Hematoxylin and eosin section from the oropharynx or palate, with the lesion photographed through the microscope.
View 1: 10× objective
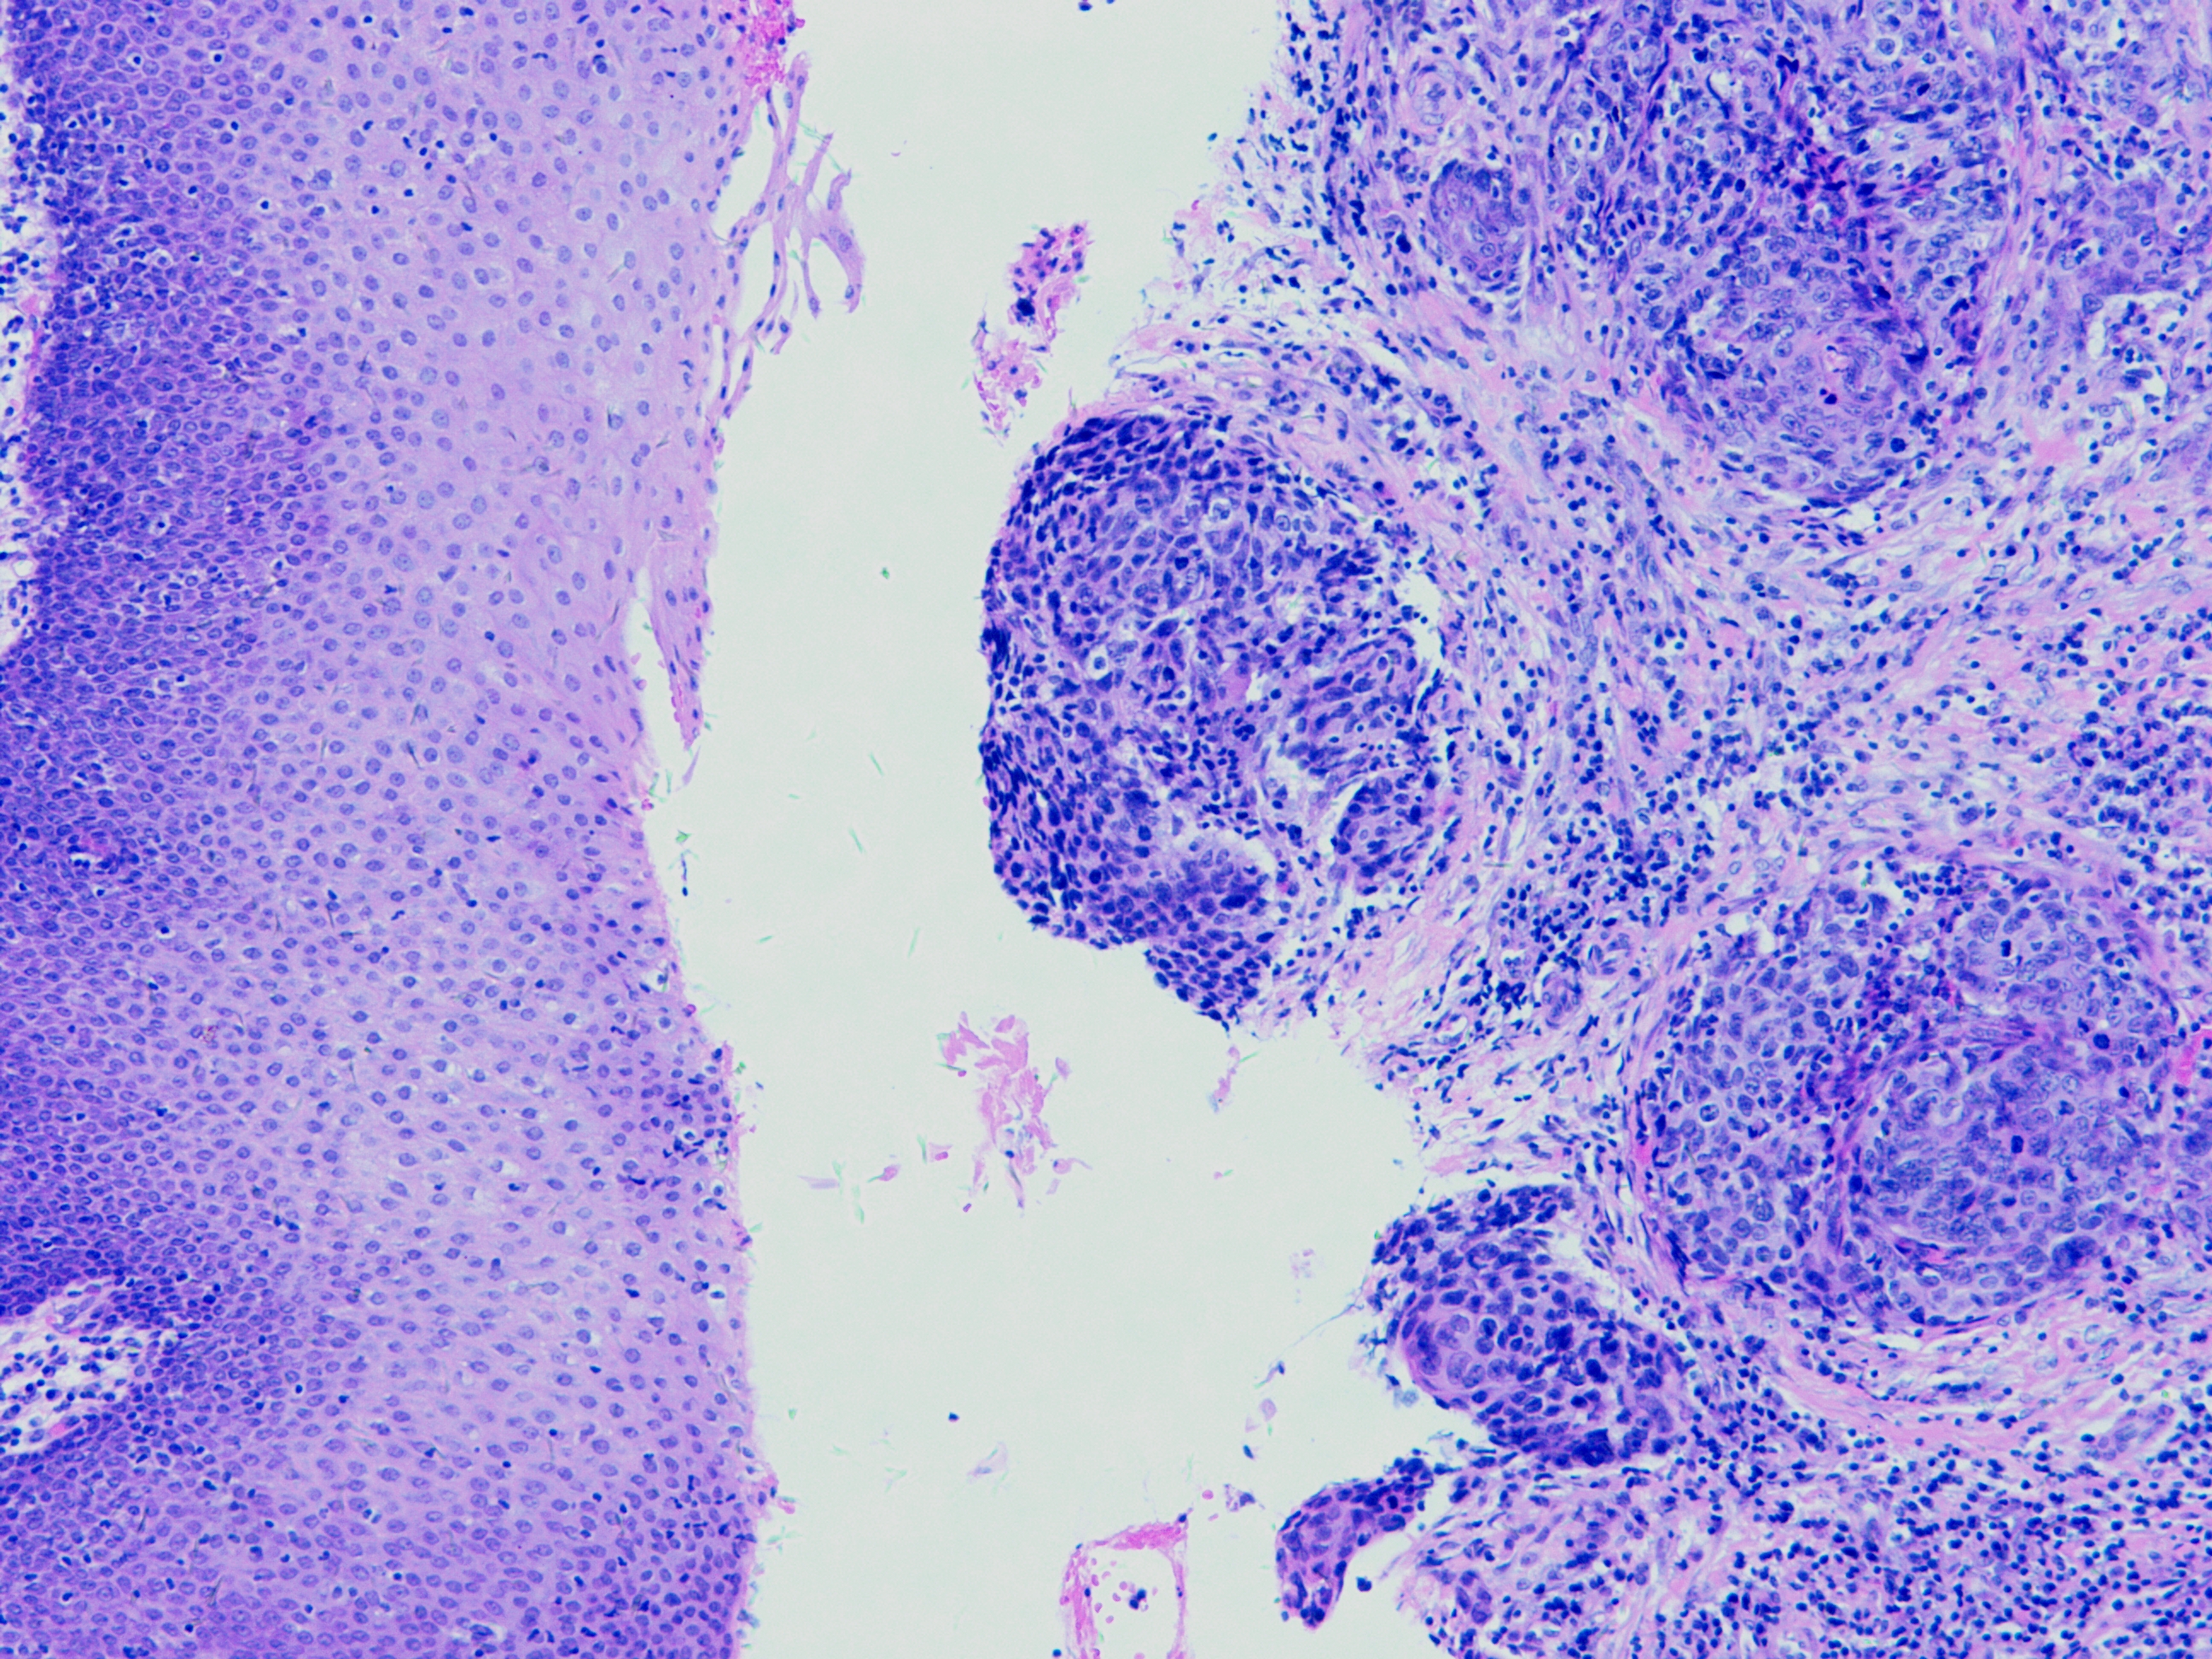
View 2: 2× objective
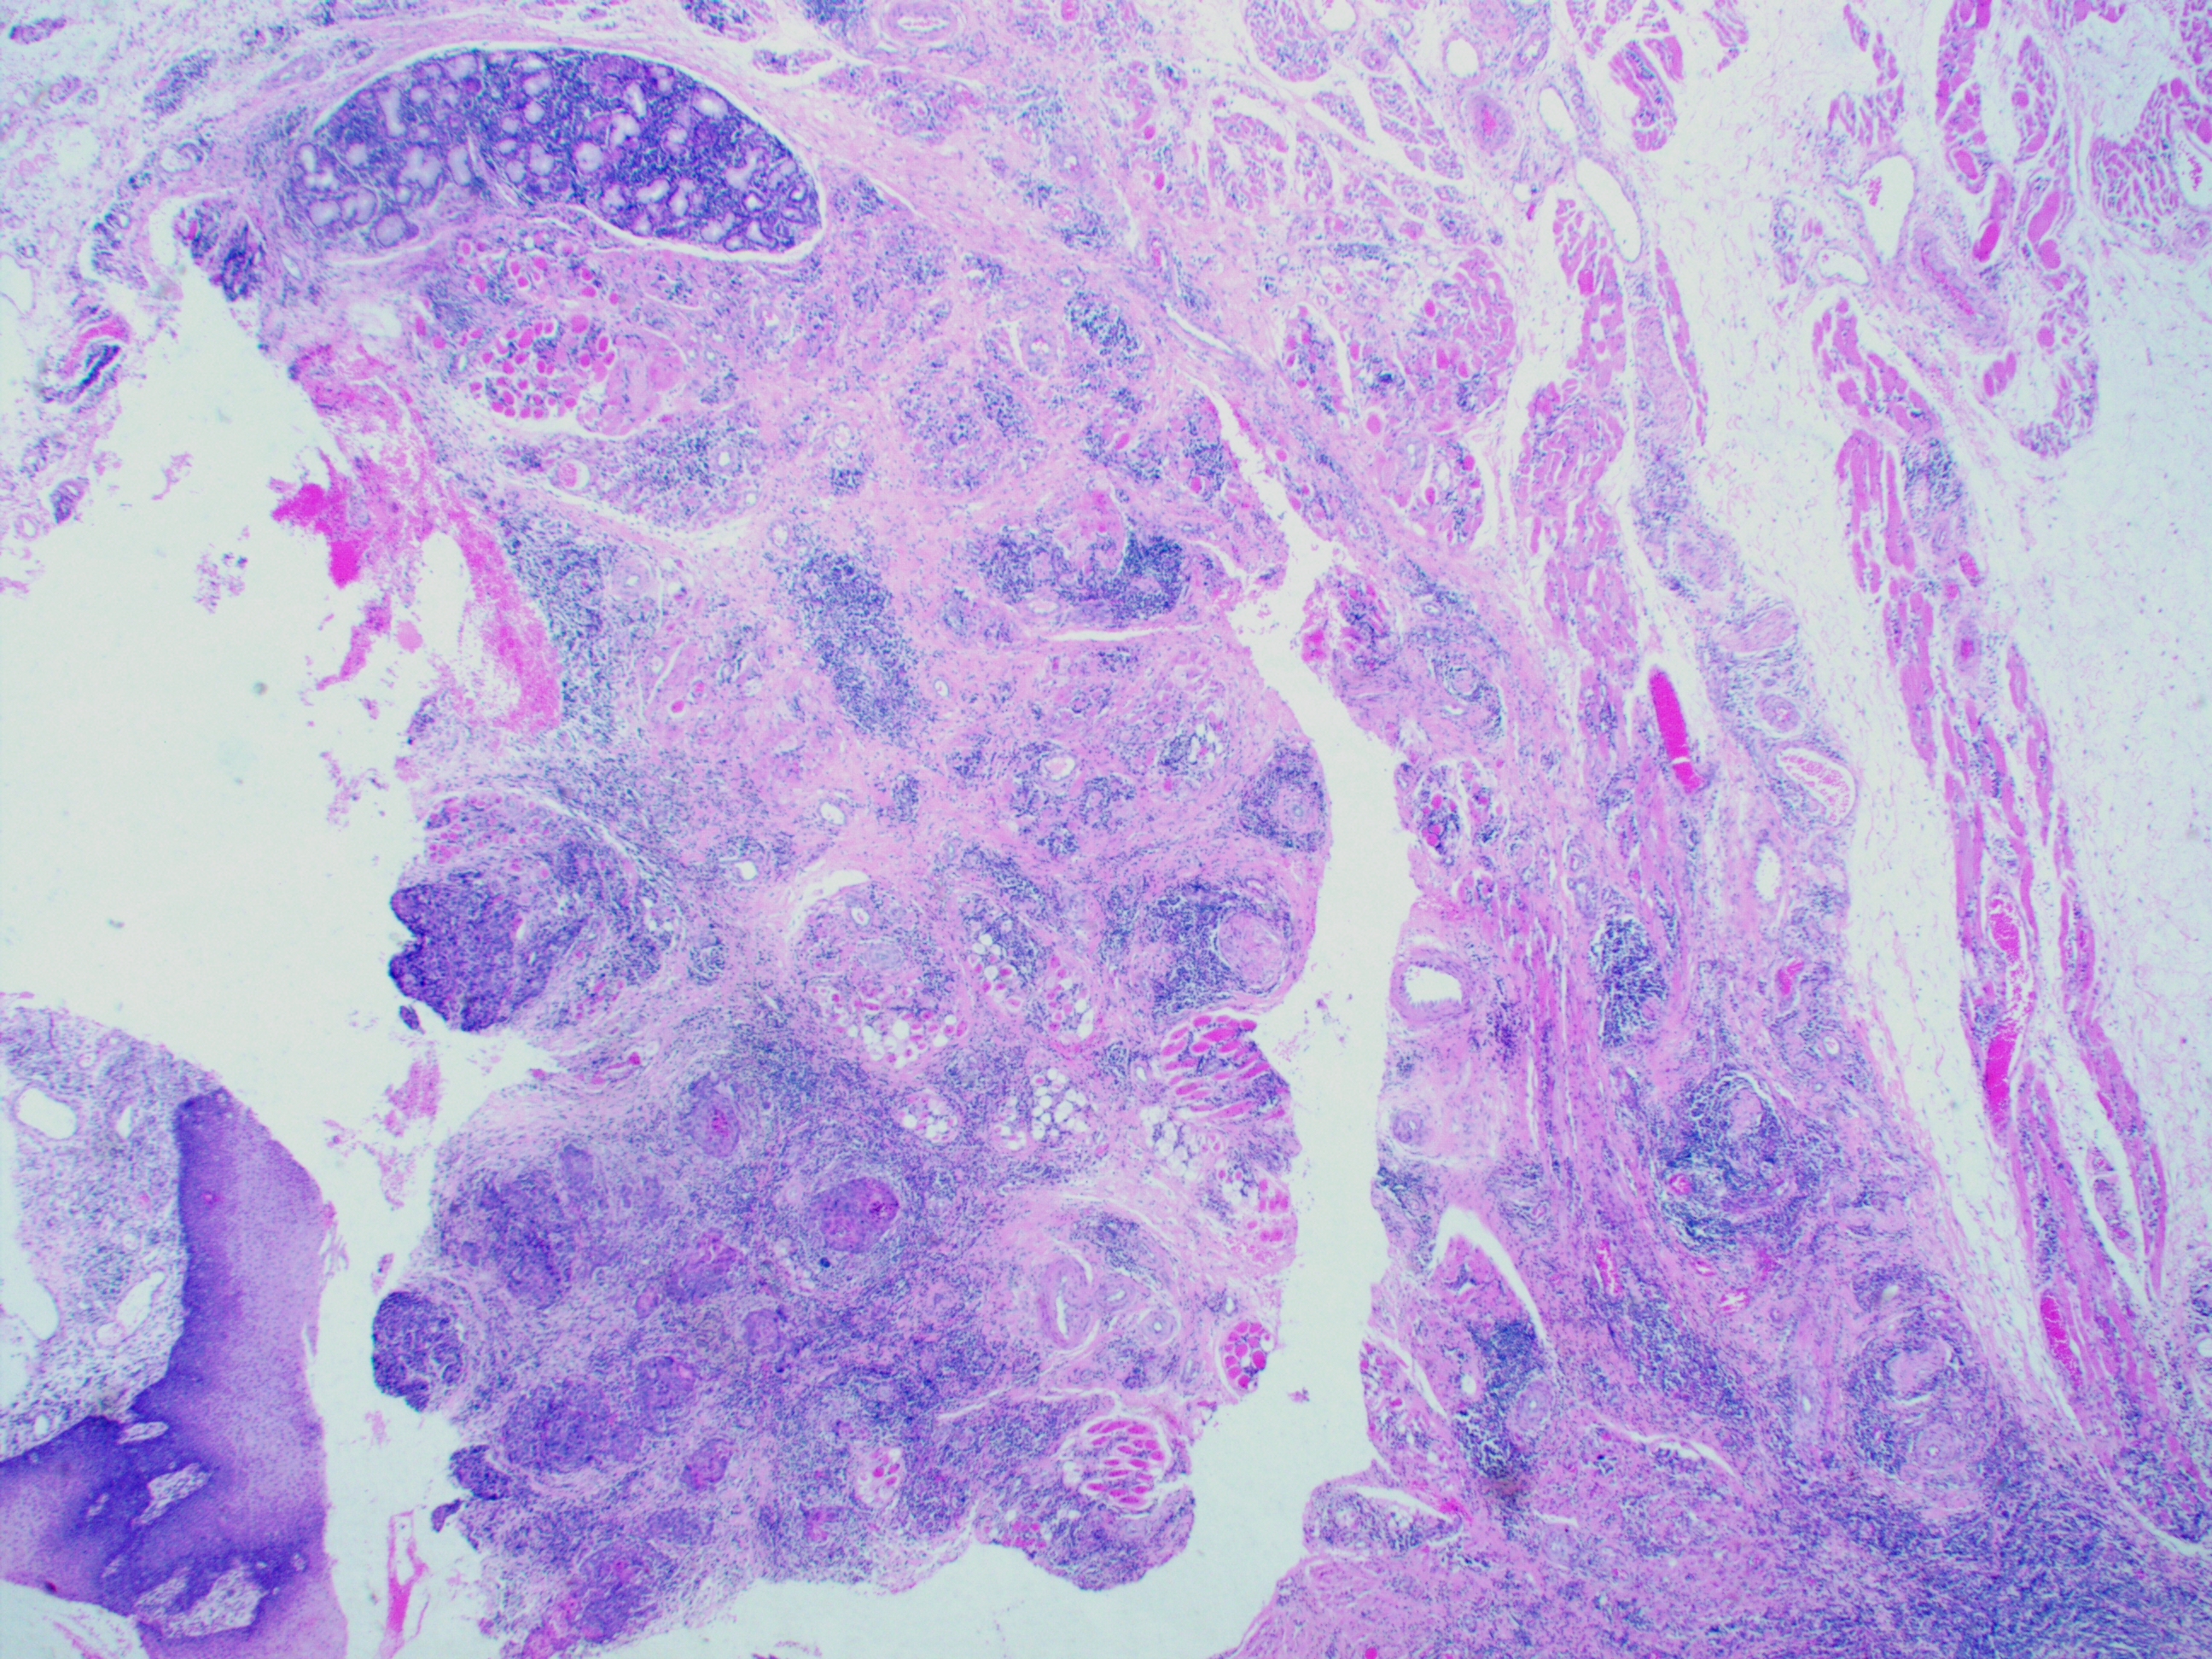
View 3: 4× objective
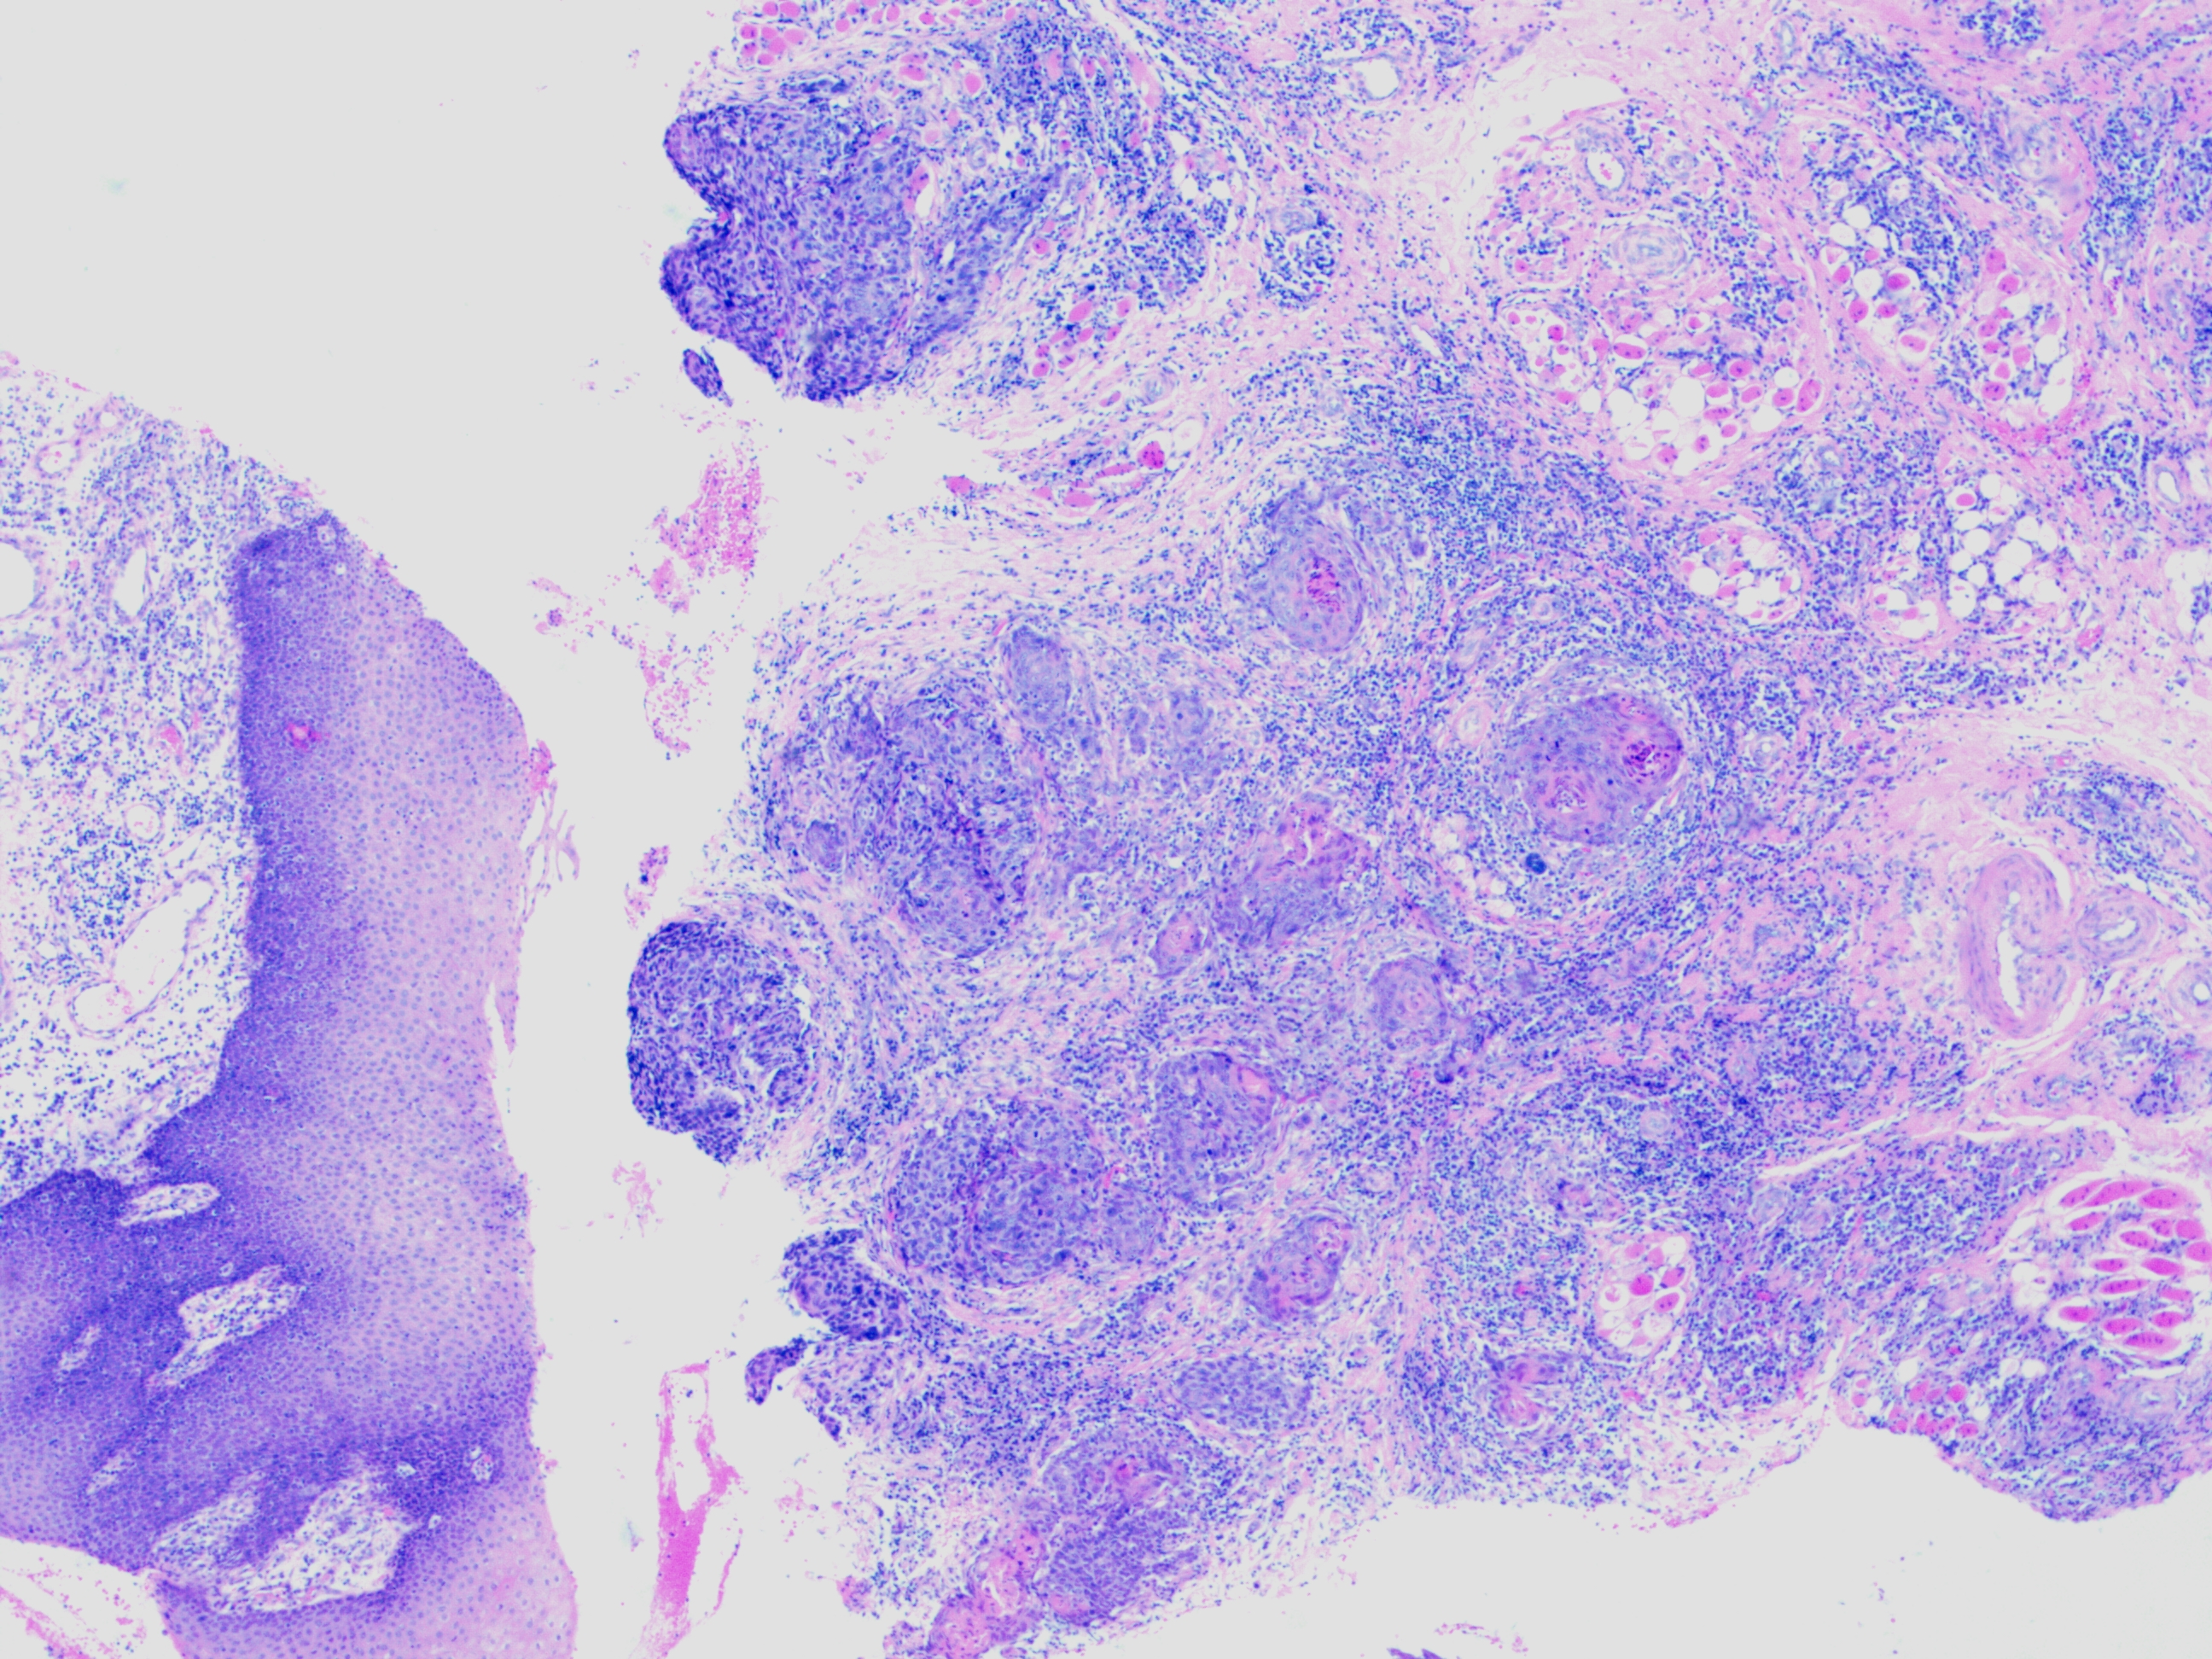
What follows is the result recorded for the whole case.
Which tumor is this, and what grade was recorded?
Moderately differentiated squamous cell carcinoma.